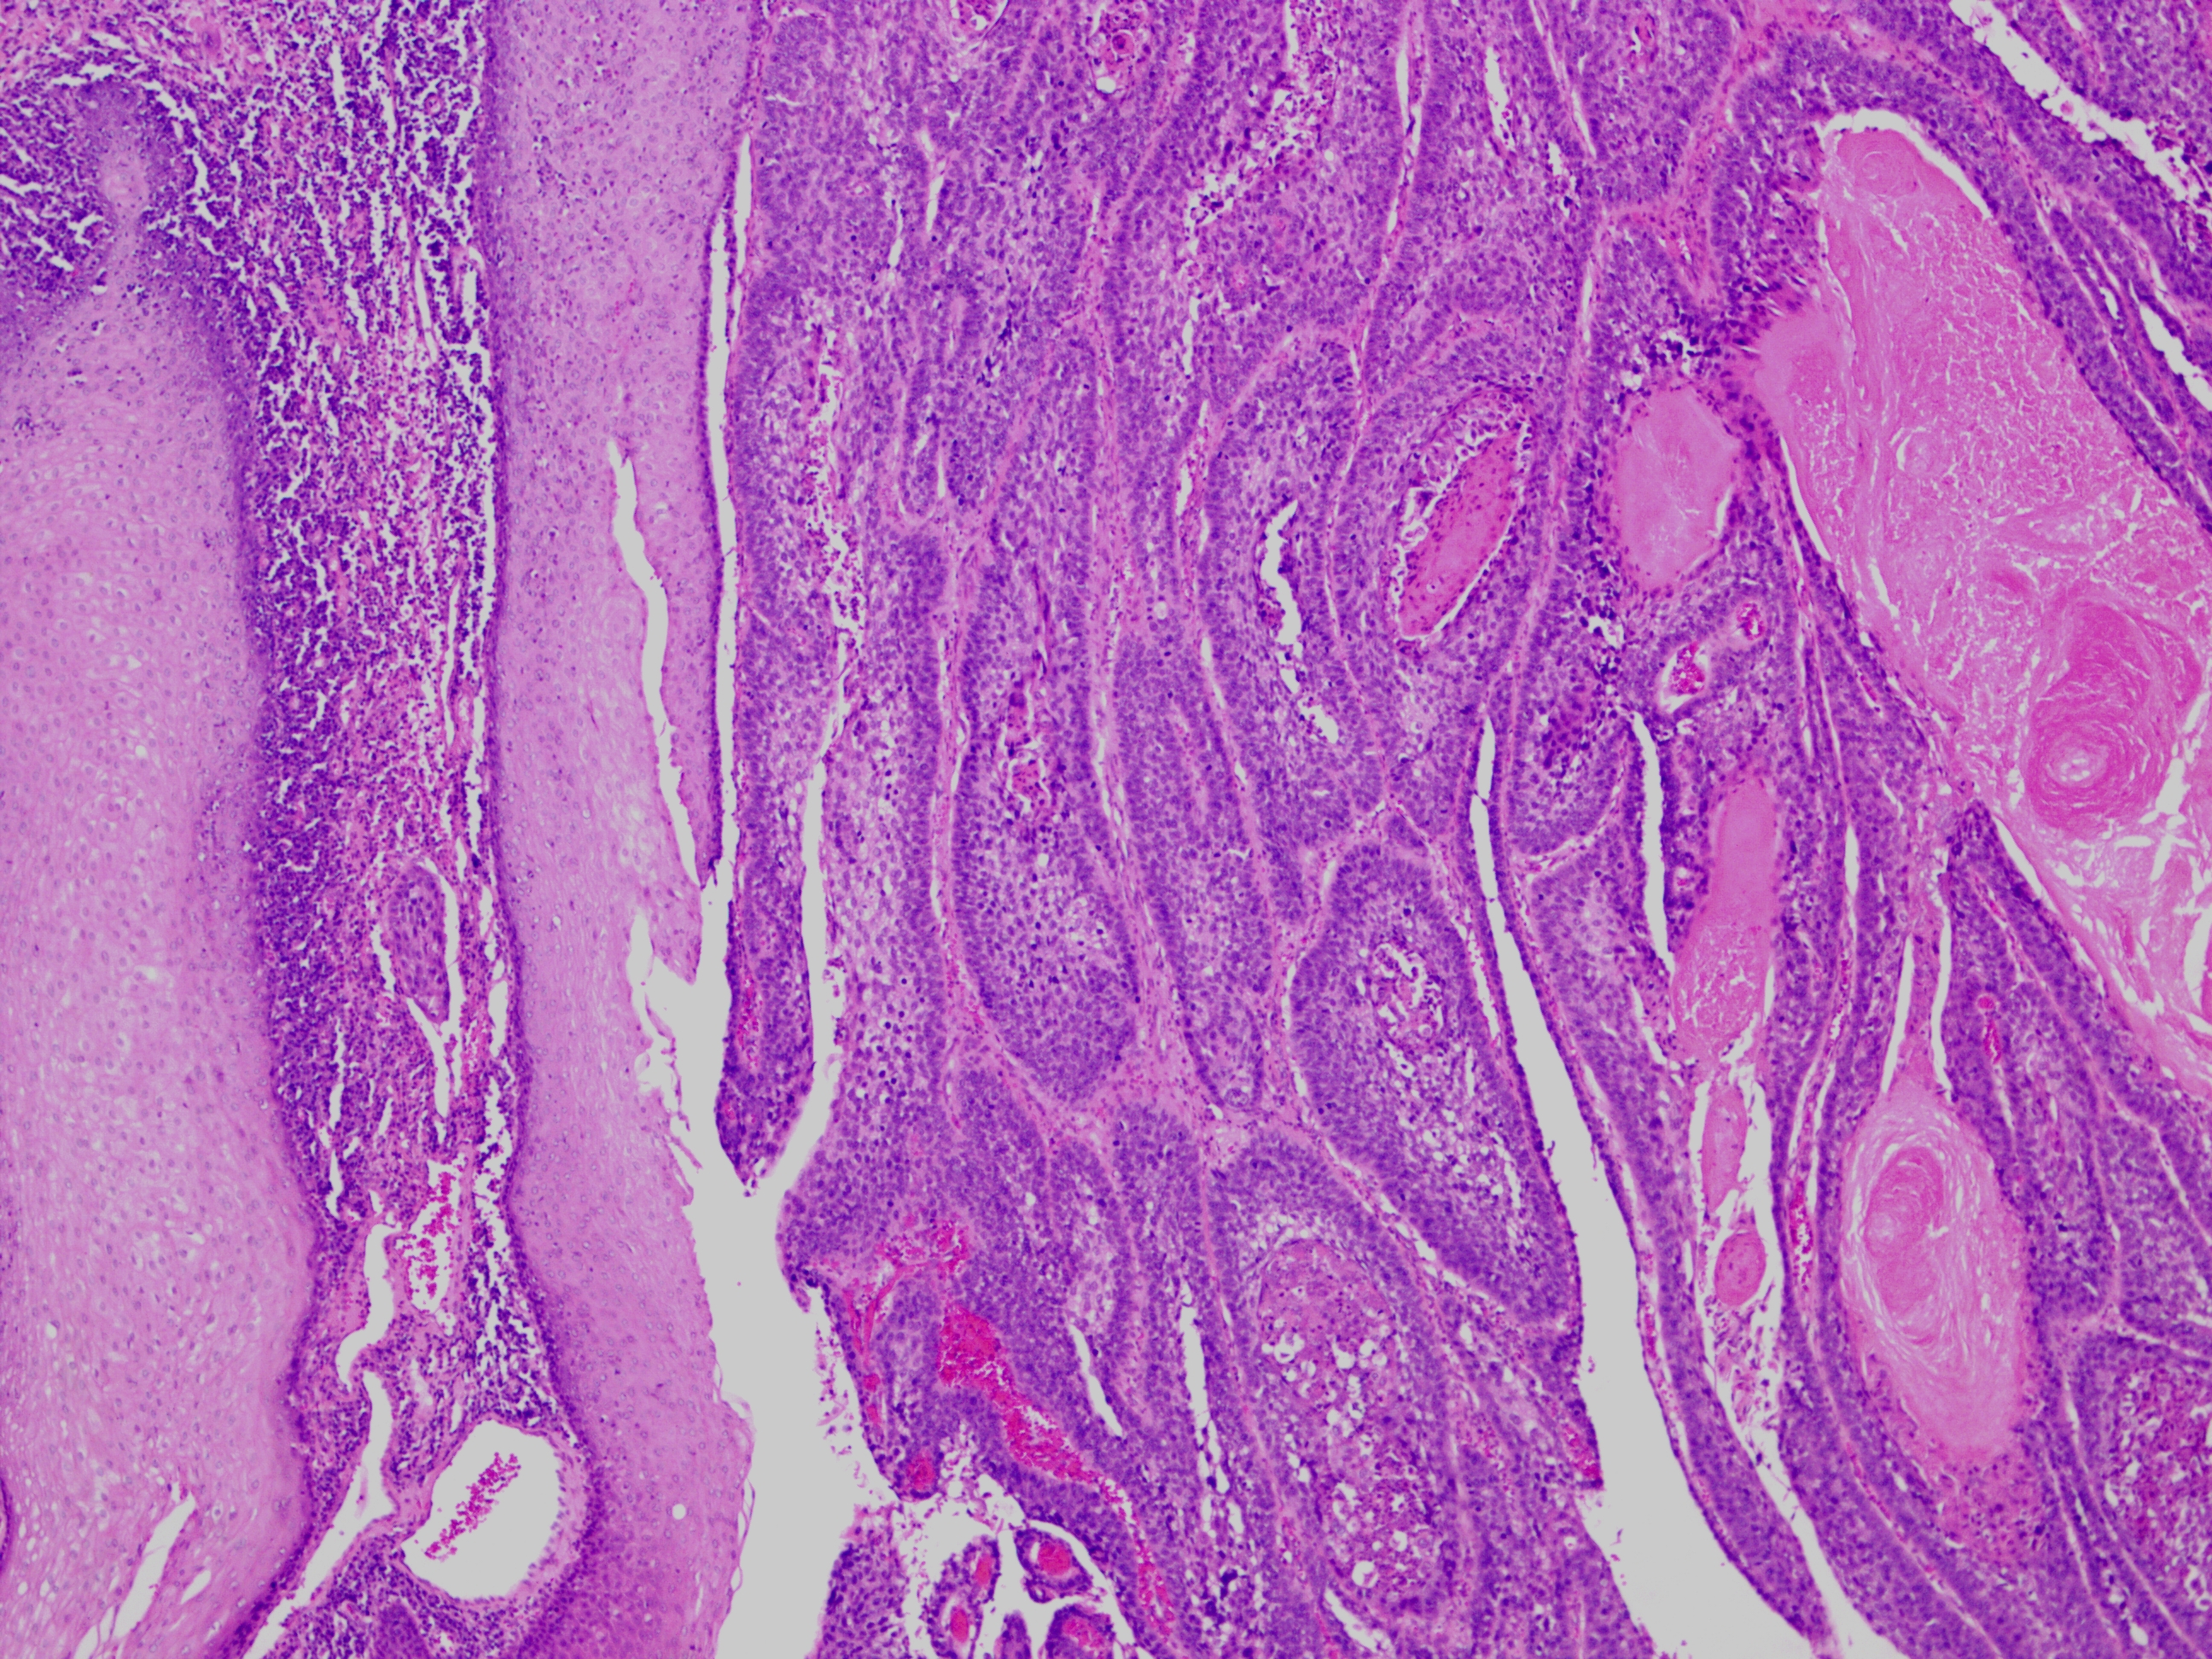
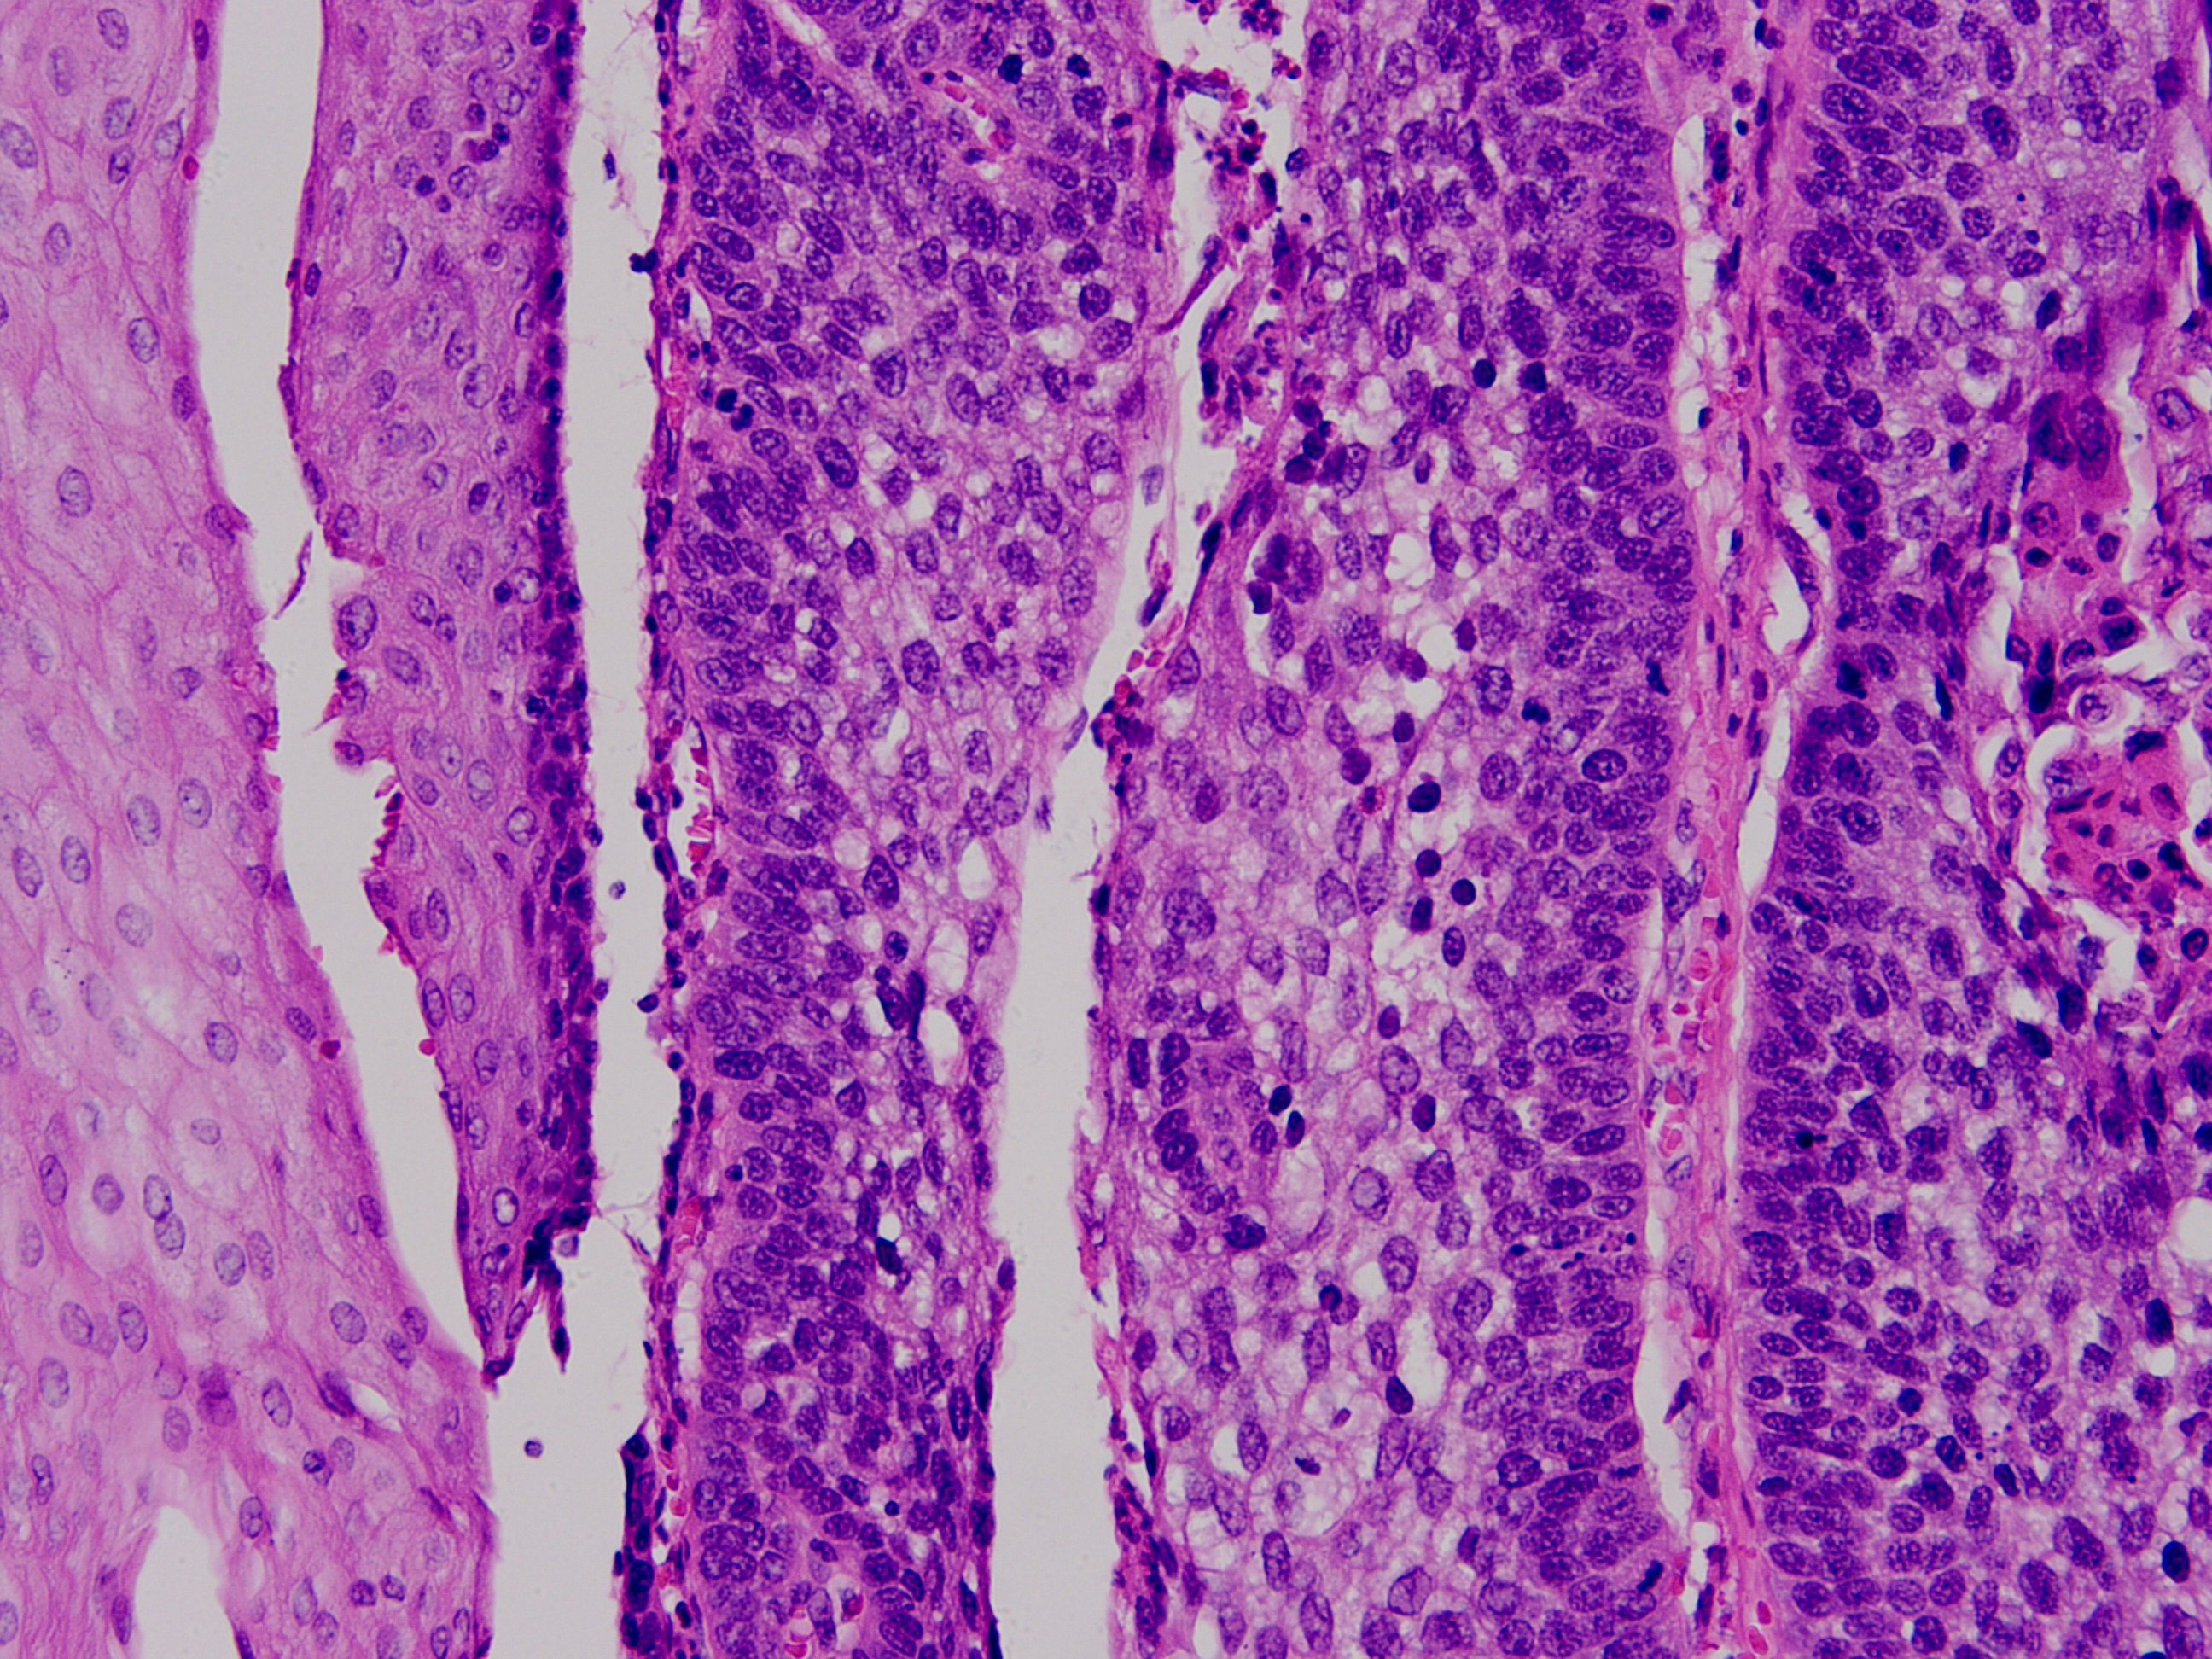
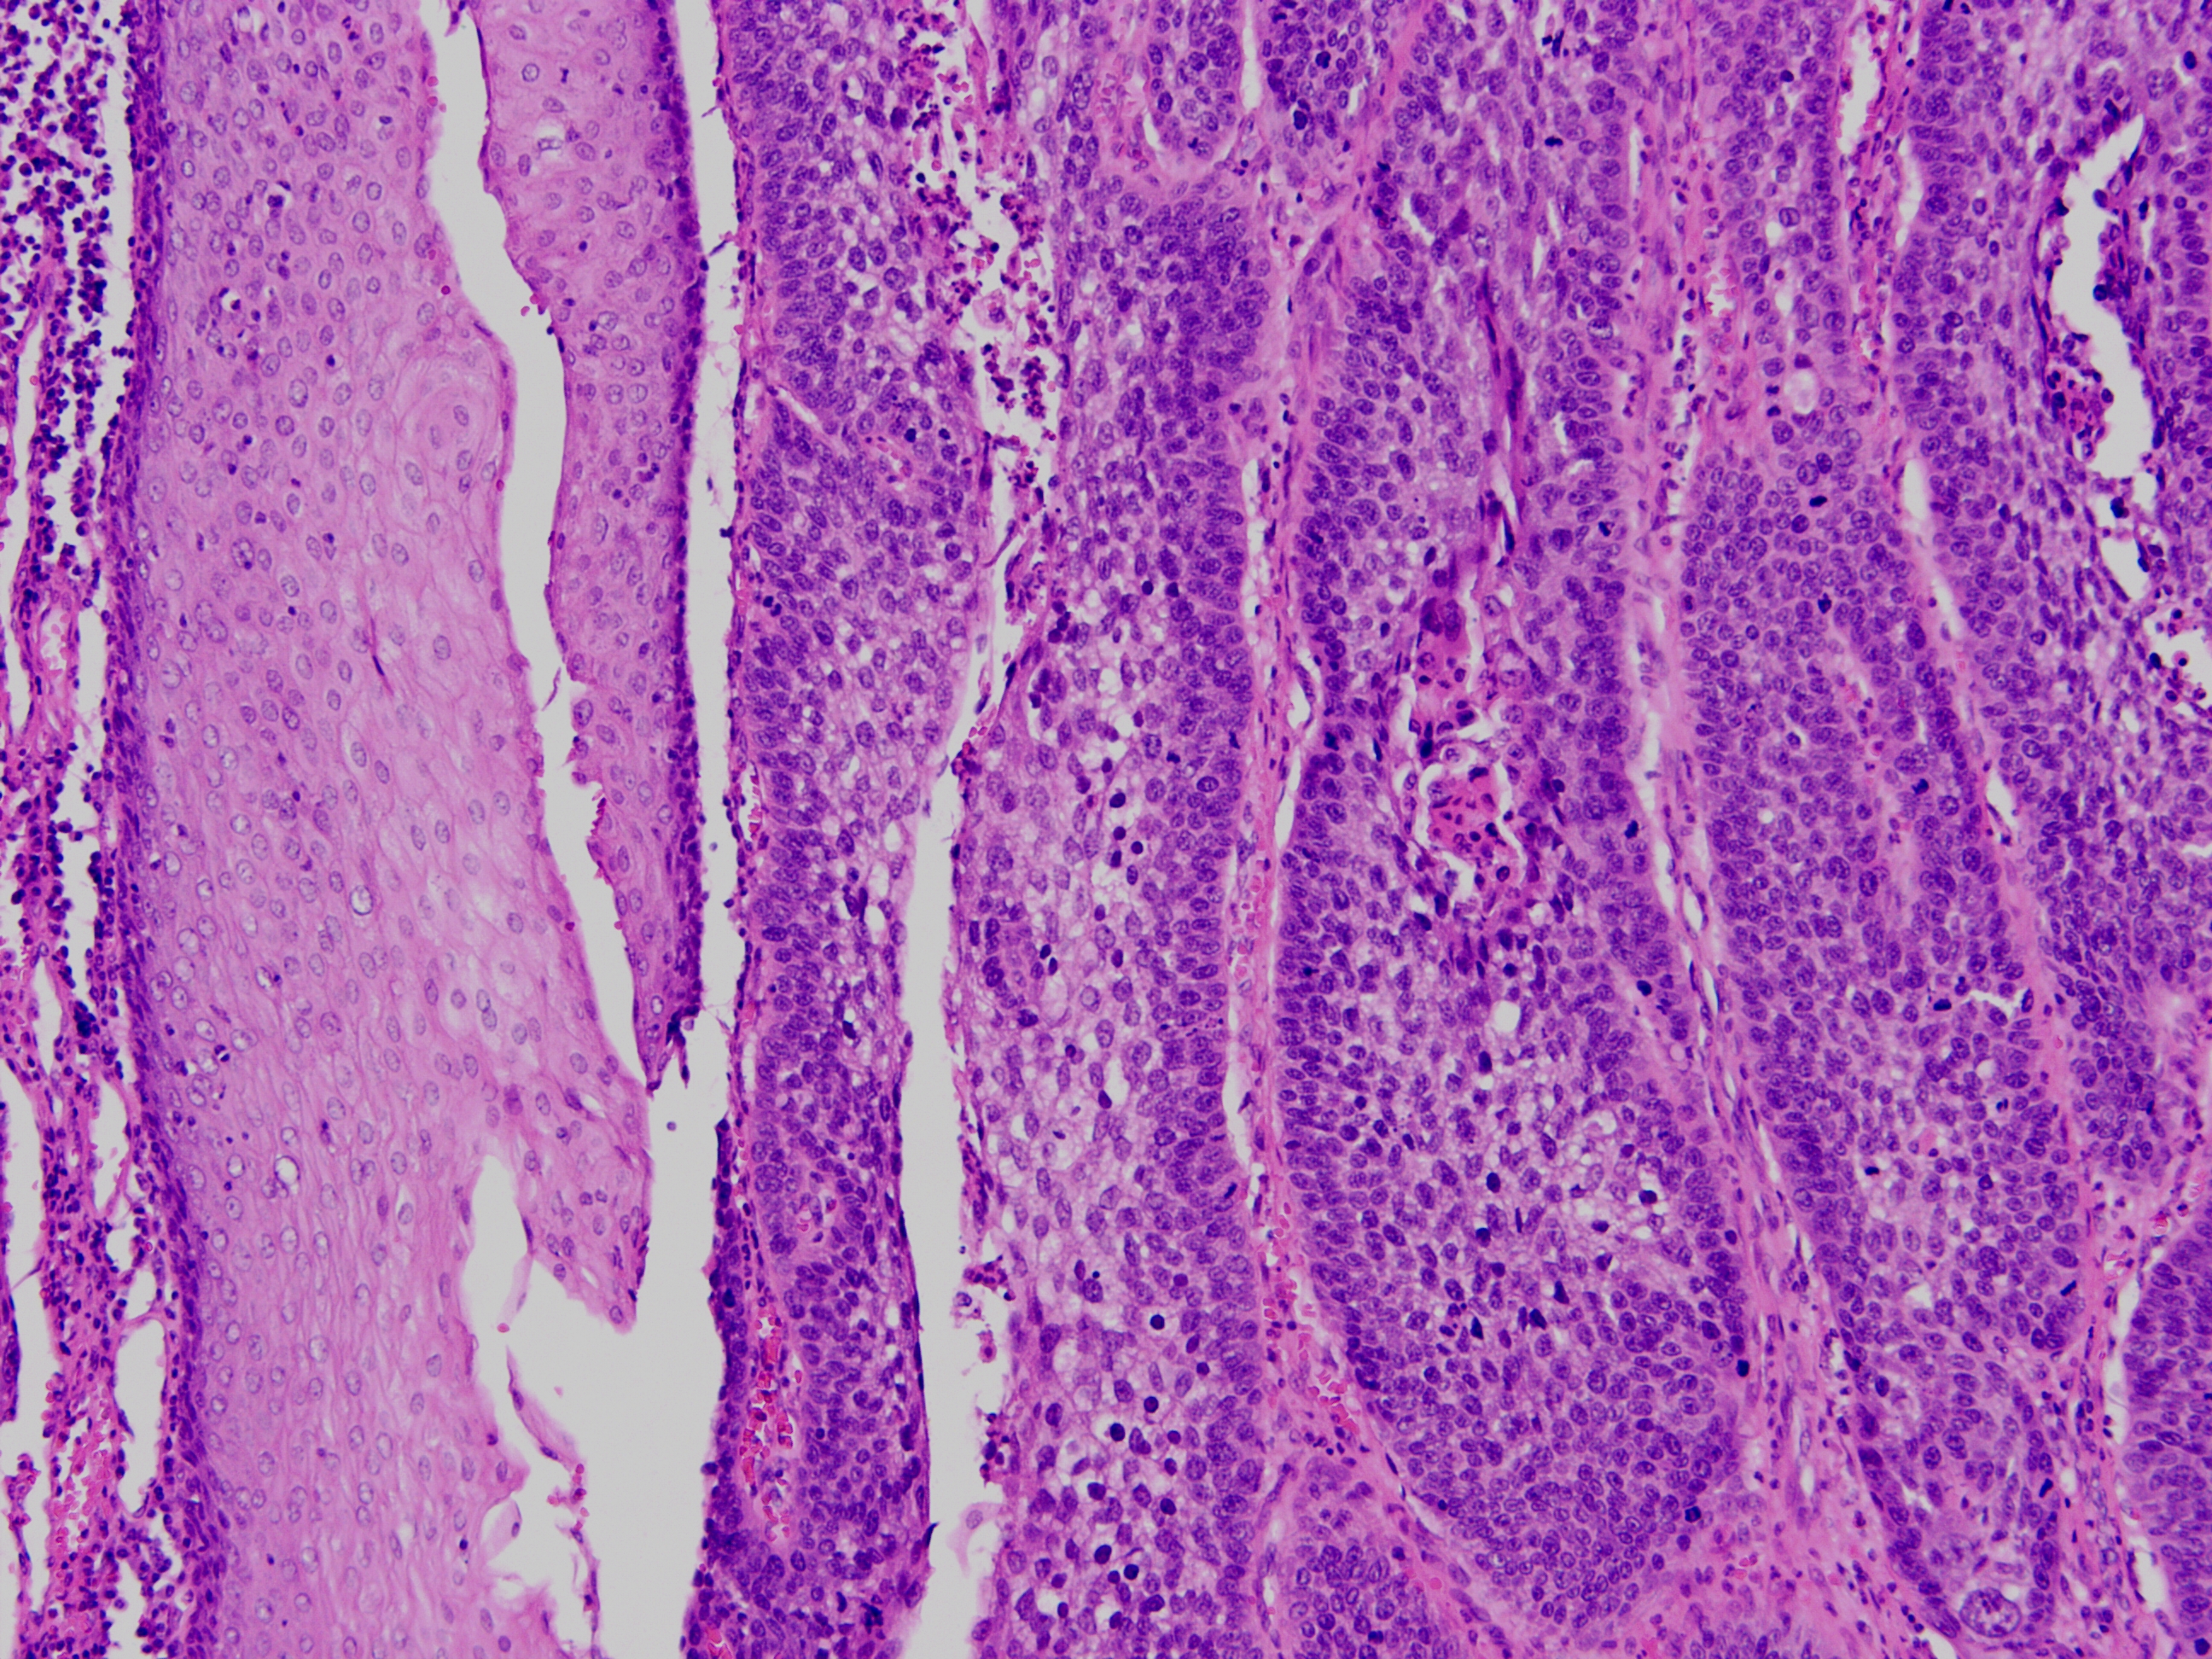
Paraffin section from the tongue, H&E: three microscope photos from the lesion at ×40, ×200 and ×100, in that order.
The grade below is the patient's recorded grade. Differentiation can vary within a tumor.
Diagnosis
Moderately differentiated squamous cell carcinoma (G2).